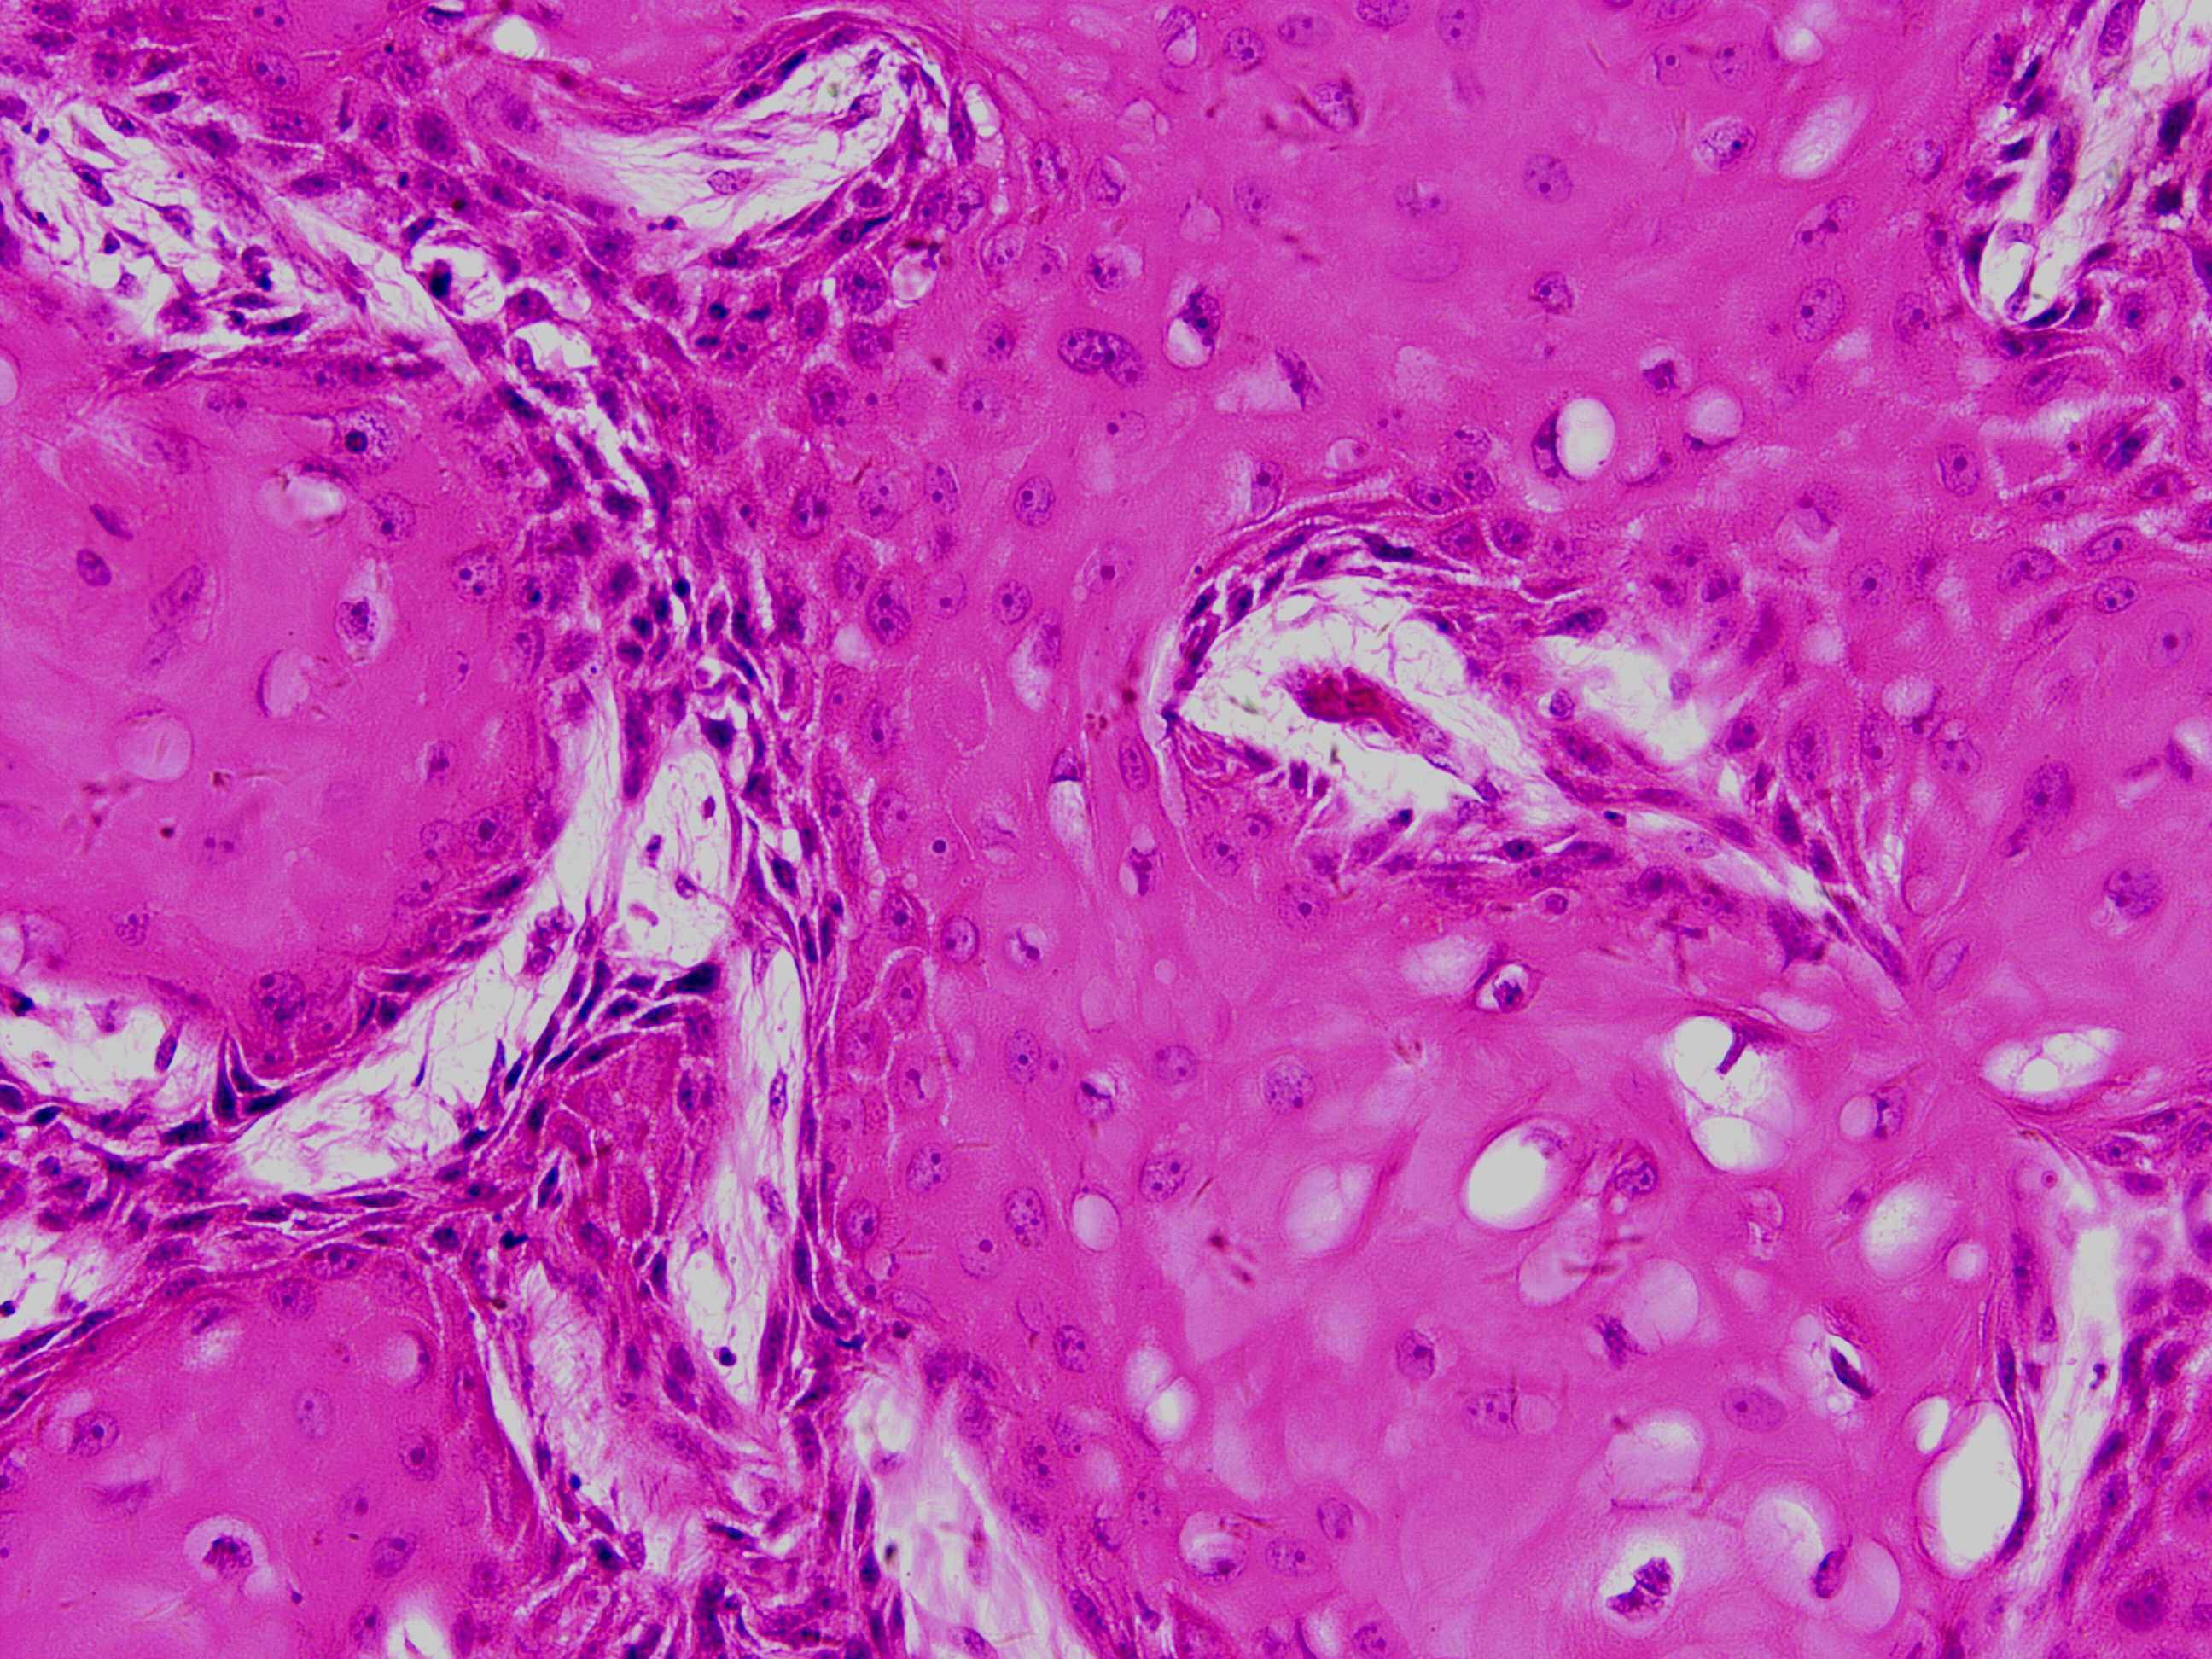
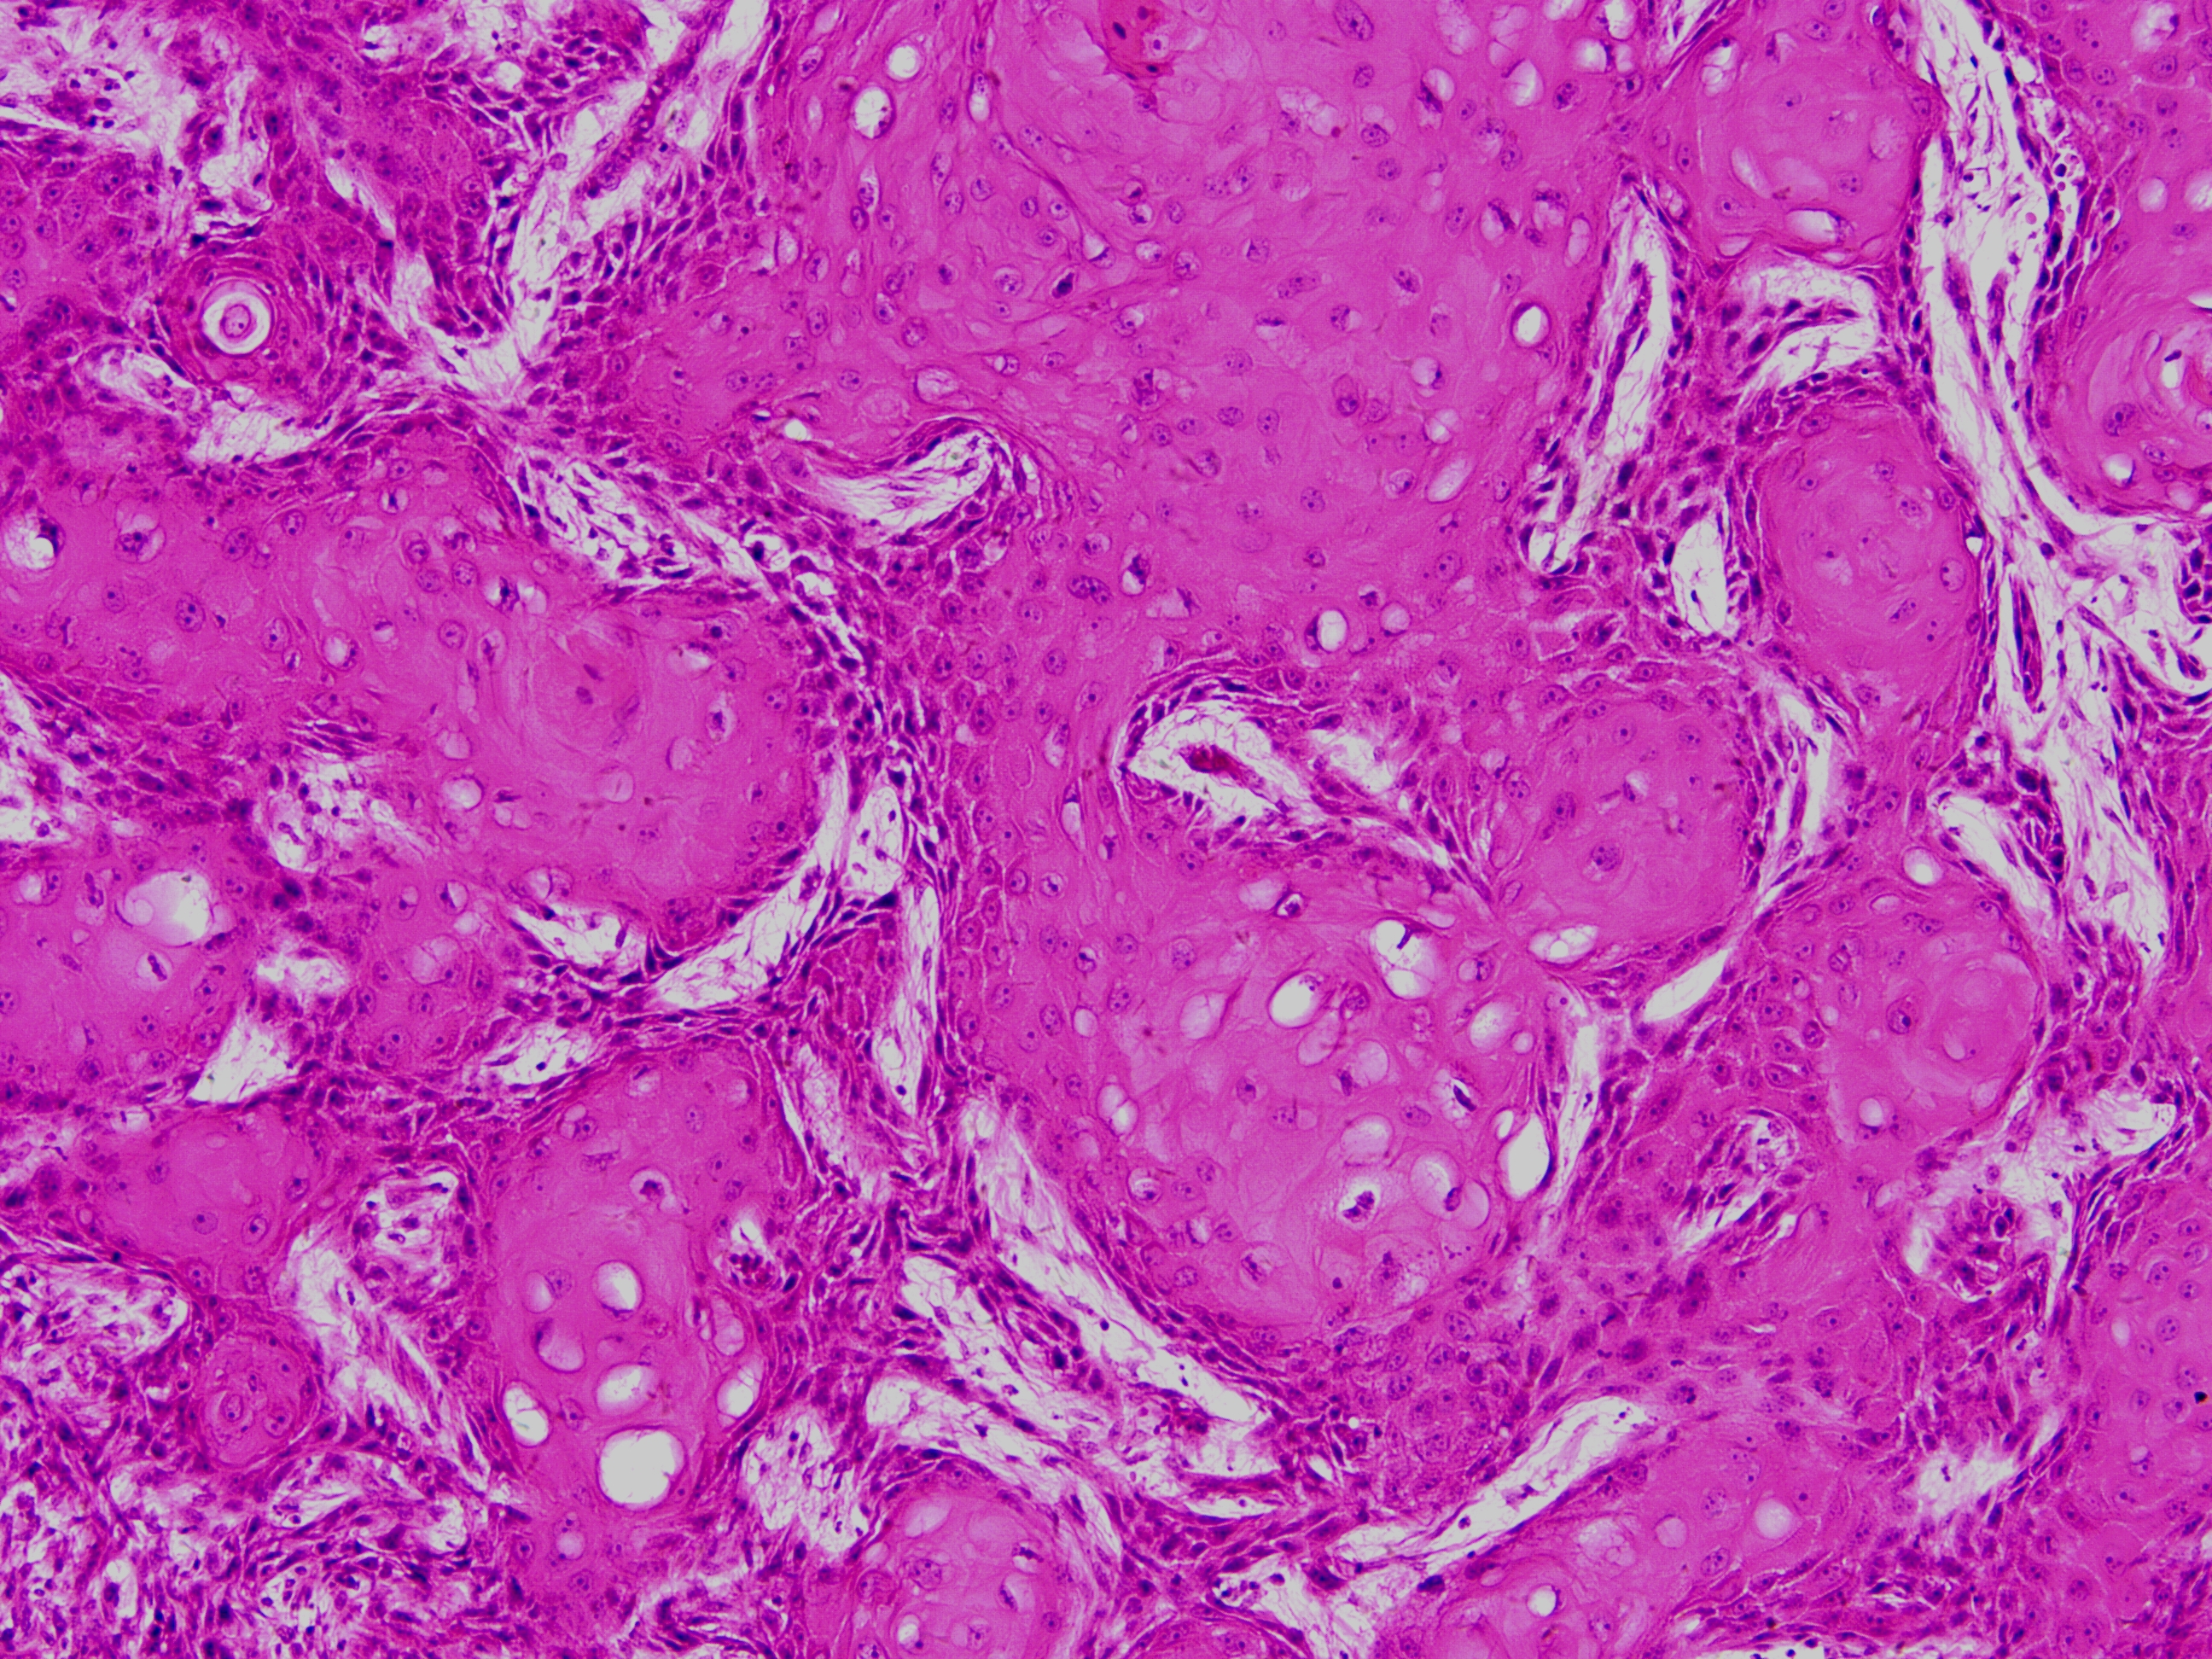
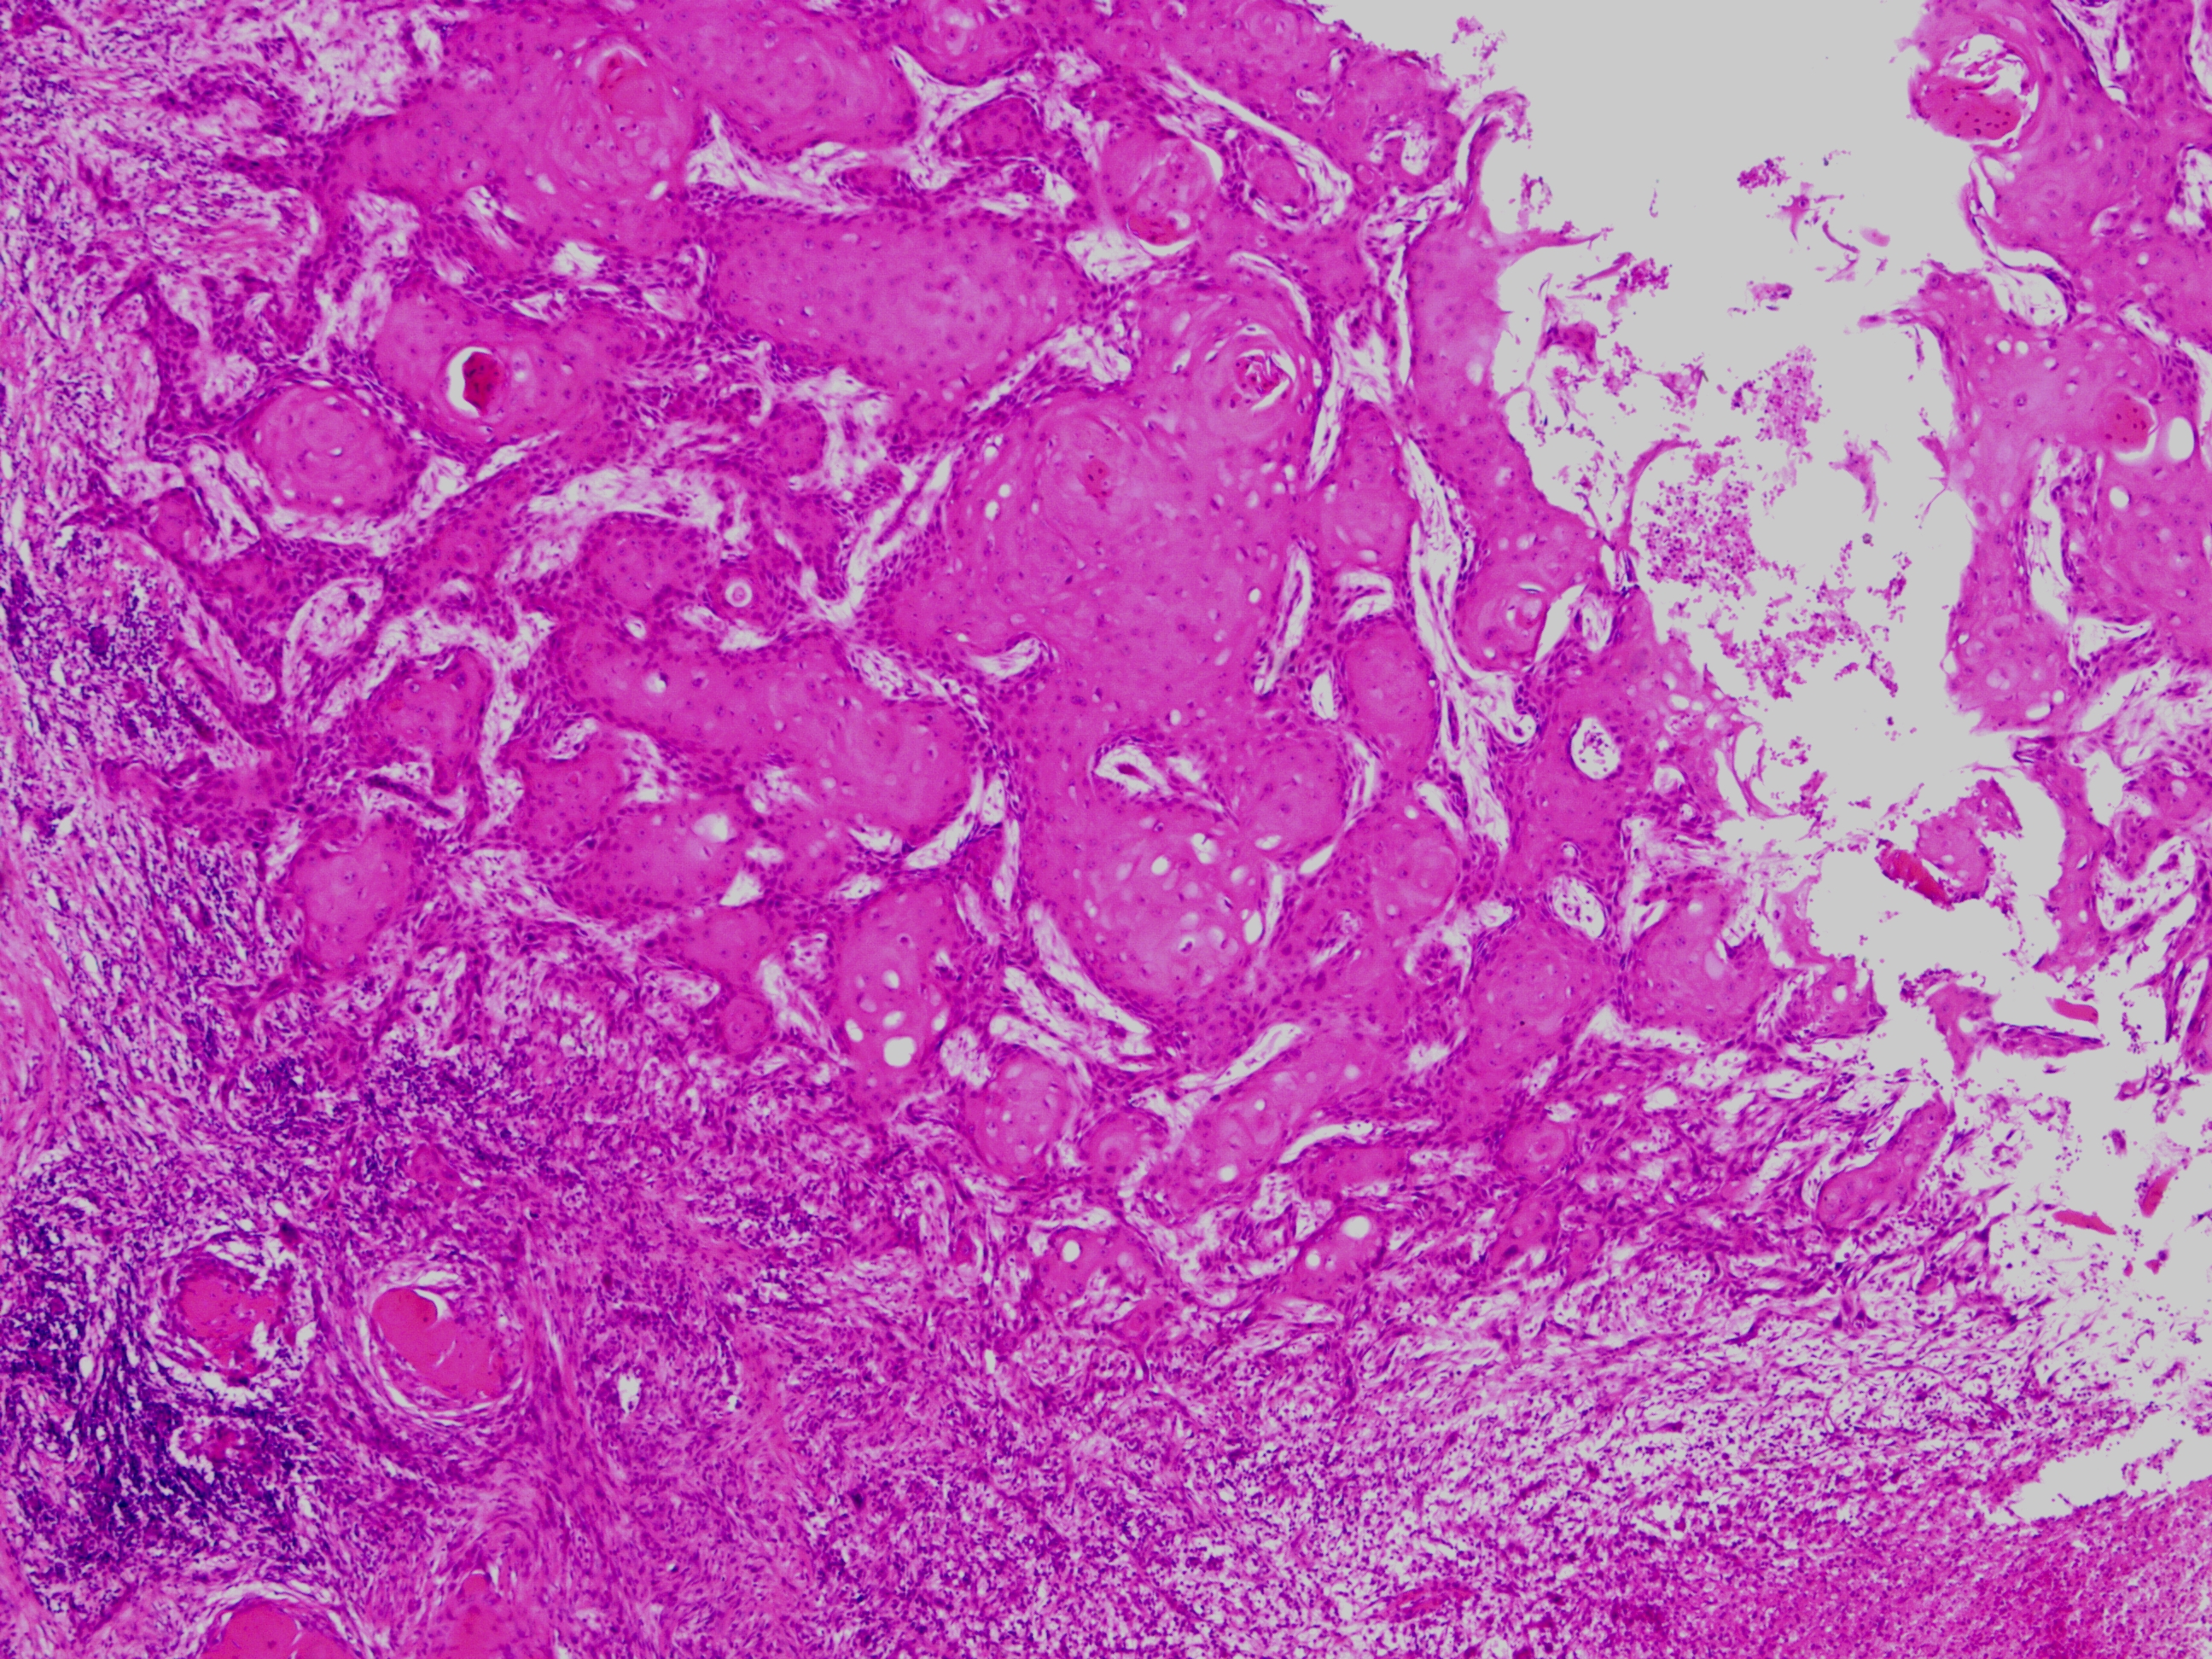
Paraffin section from the gingiva or jaw, H&E: three microscope photos from the central part of the tumor at total magnifications of 200×, 100× and 40×, in that order.
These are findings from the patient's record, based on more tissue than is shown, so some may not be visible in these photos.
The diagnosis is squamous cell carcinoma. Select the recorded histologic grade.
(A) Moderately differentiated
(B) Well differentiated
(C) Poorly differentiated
Well differentiated (option B).
The record does not list intravascular tumor emboli, perineural invasion or lymph node metastasis. The surgical margin was recorded as negative.